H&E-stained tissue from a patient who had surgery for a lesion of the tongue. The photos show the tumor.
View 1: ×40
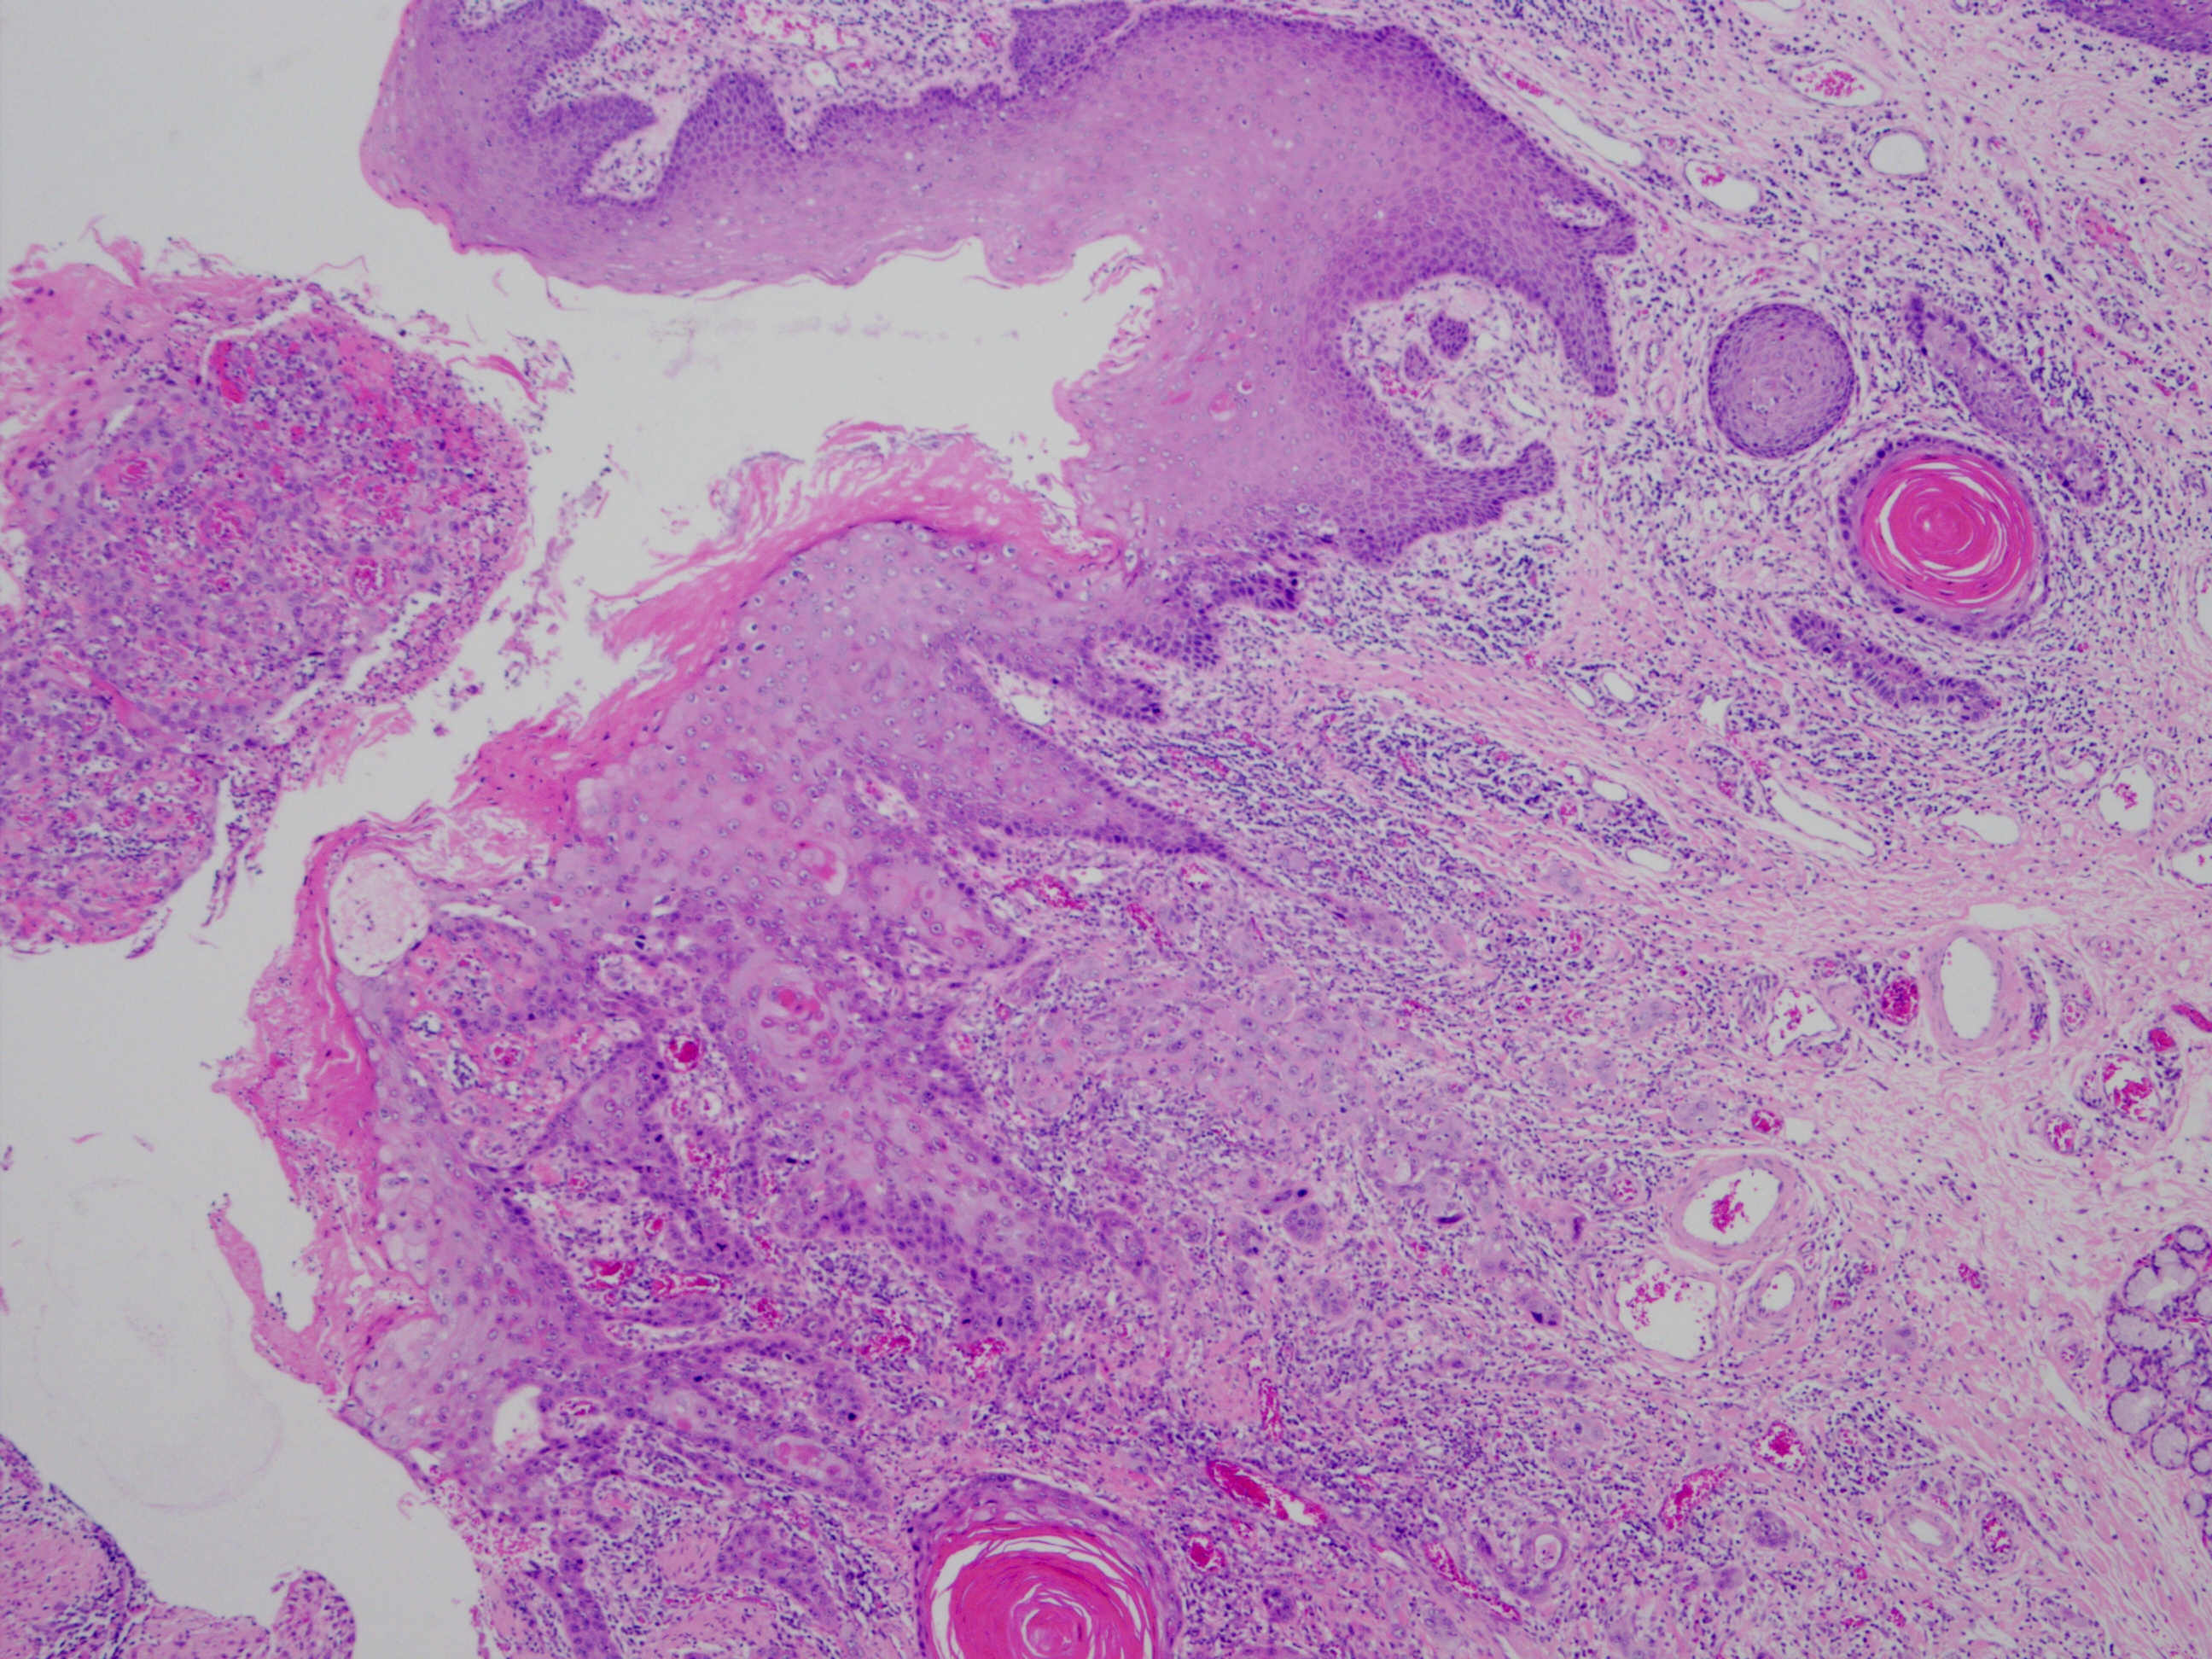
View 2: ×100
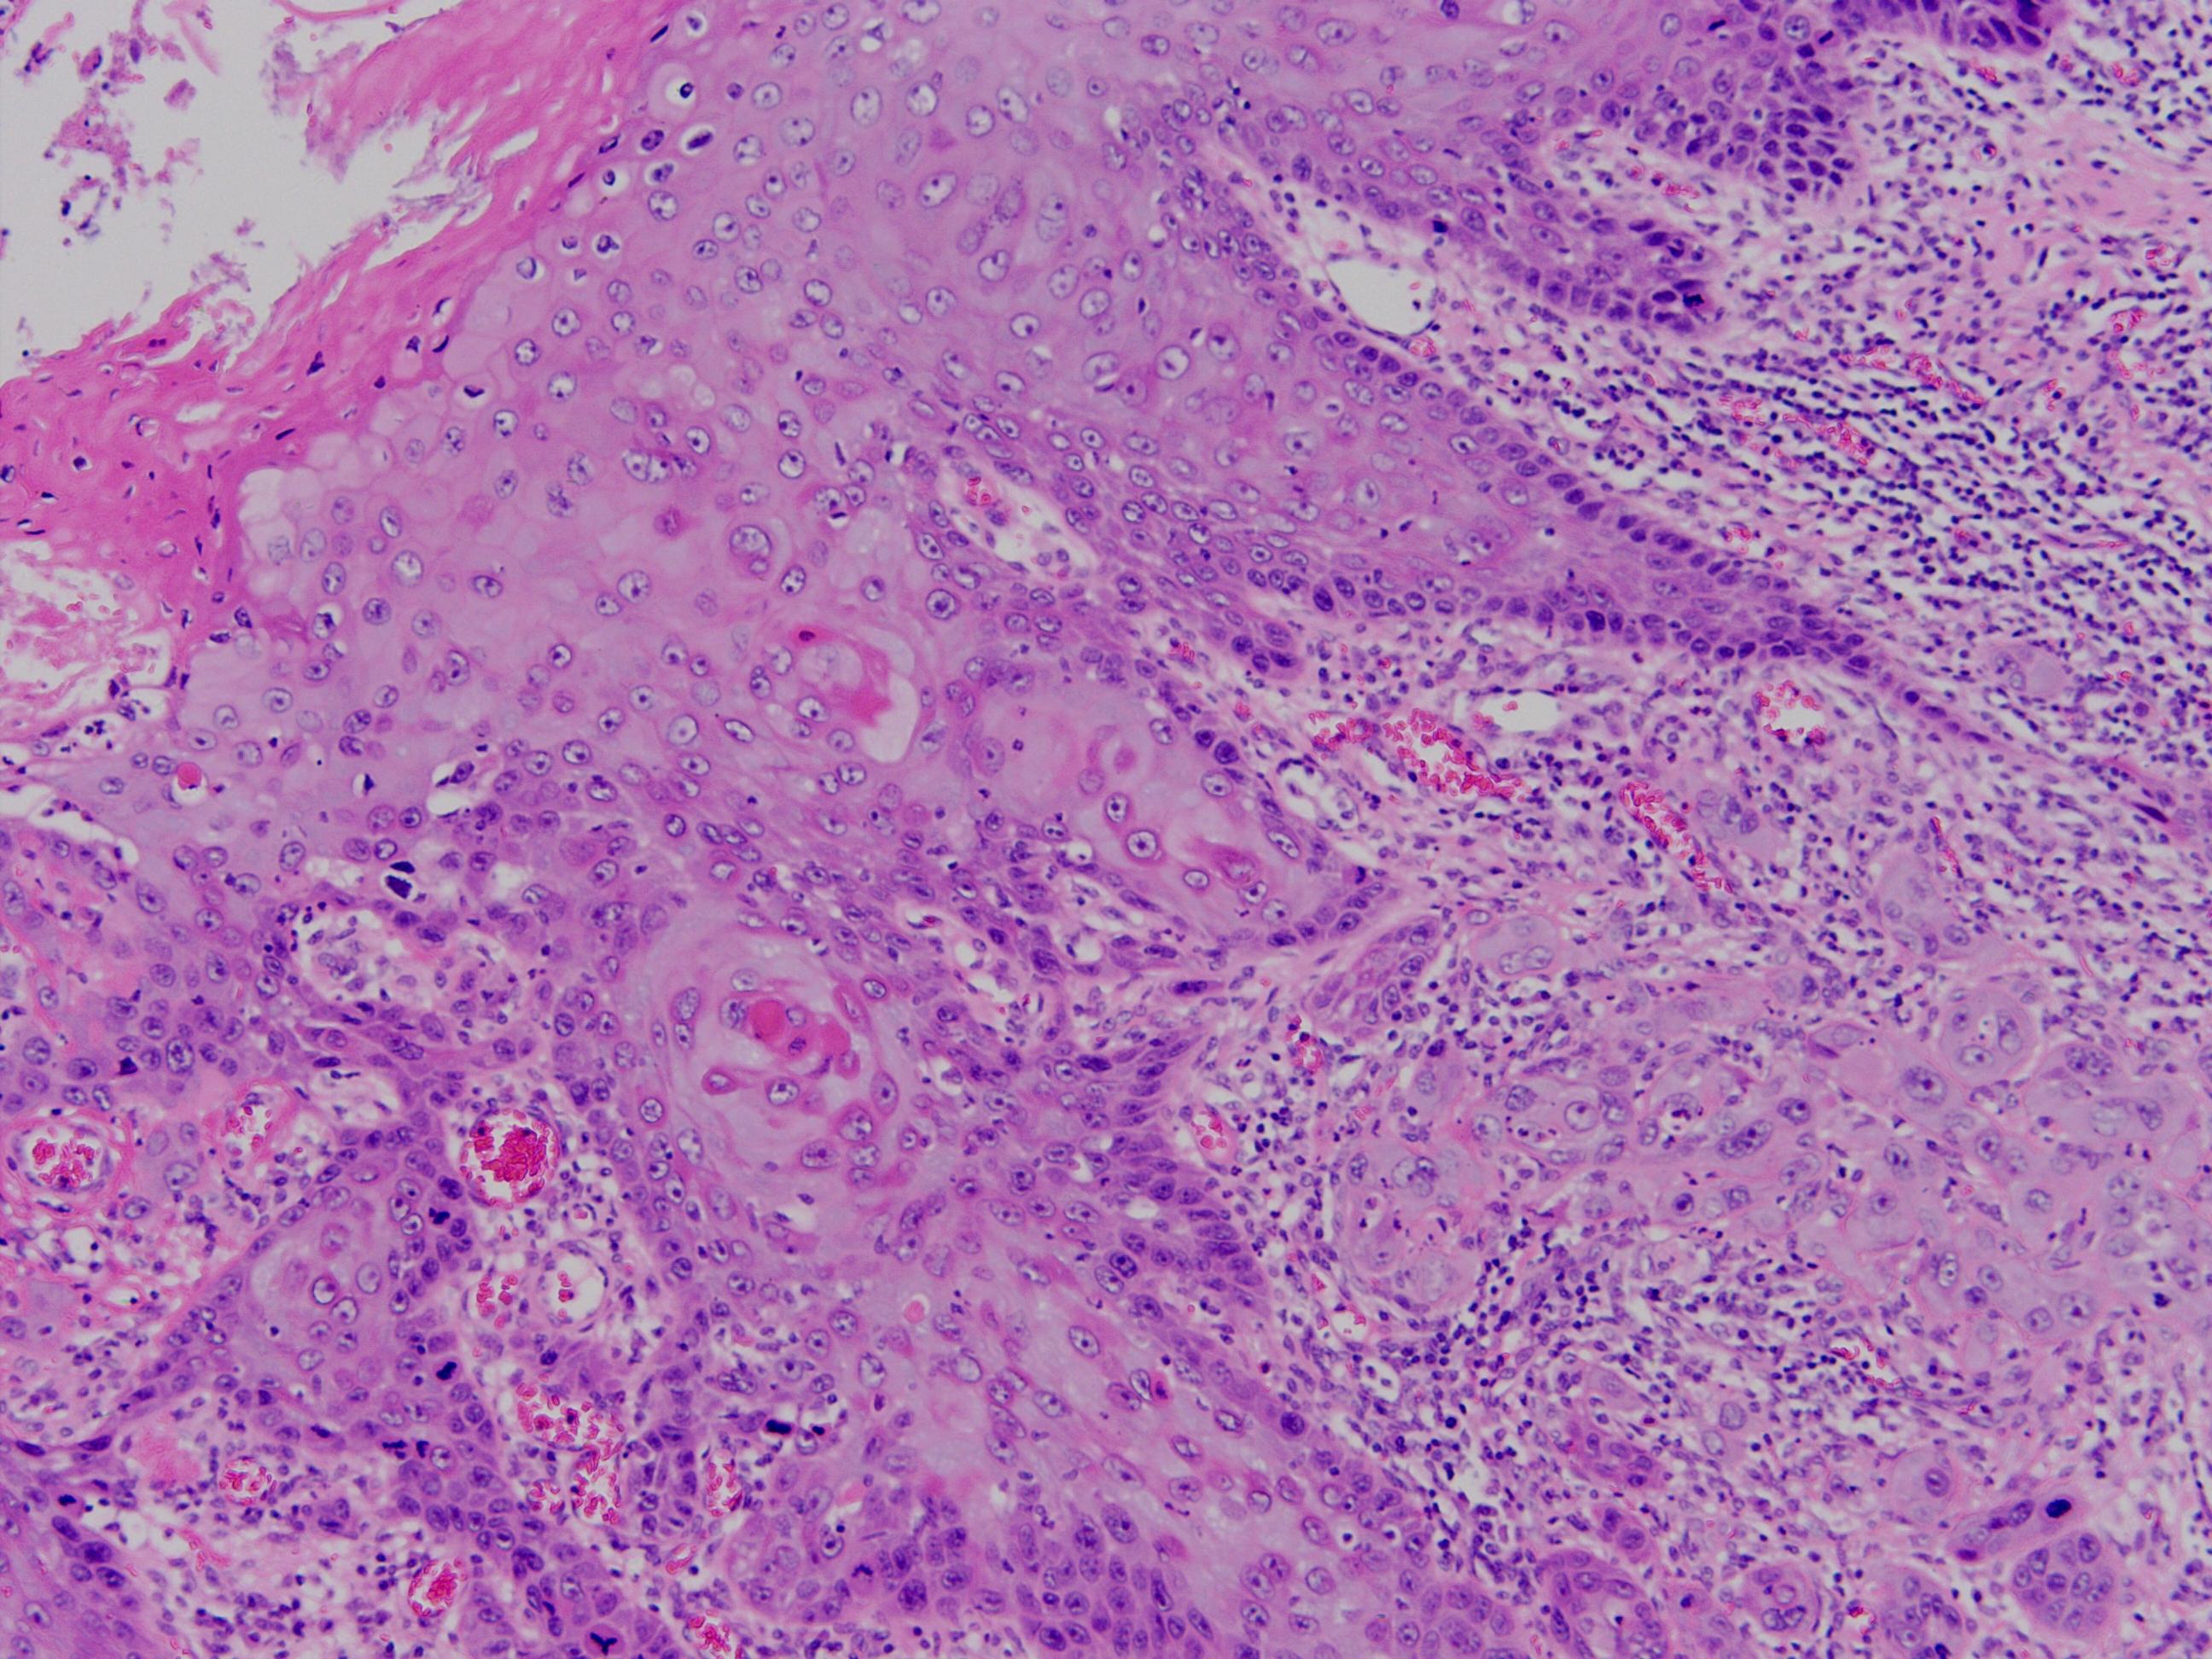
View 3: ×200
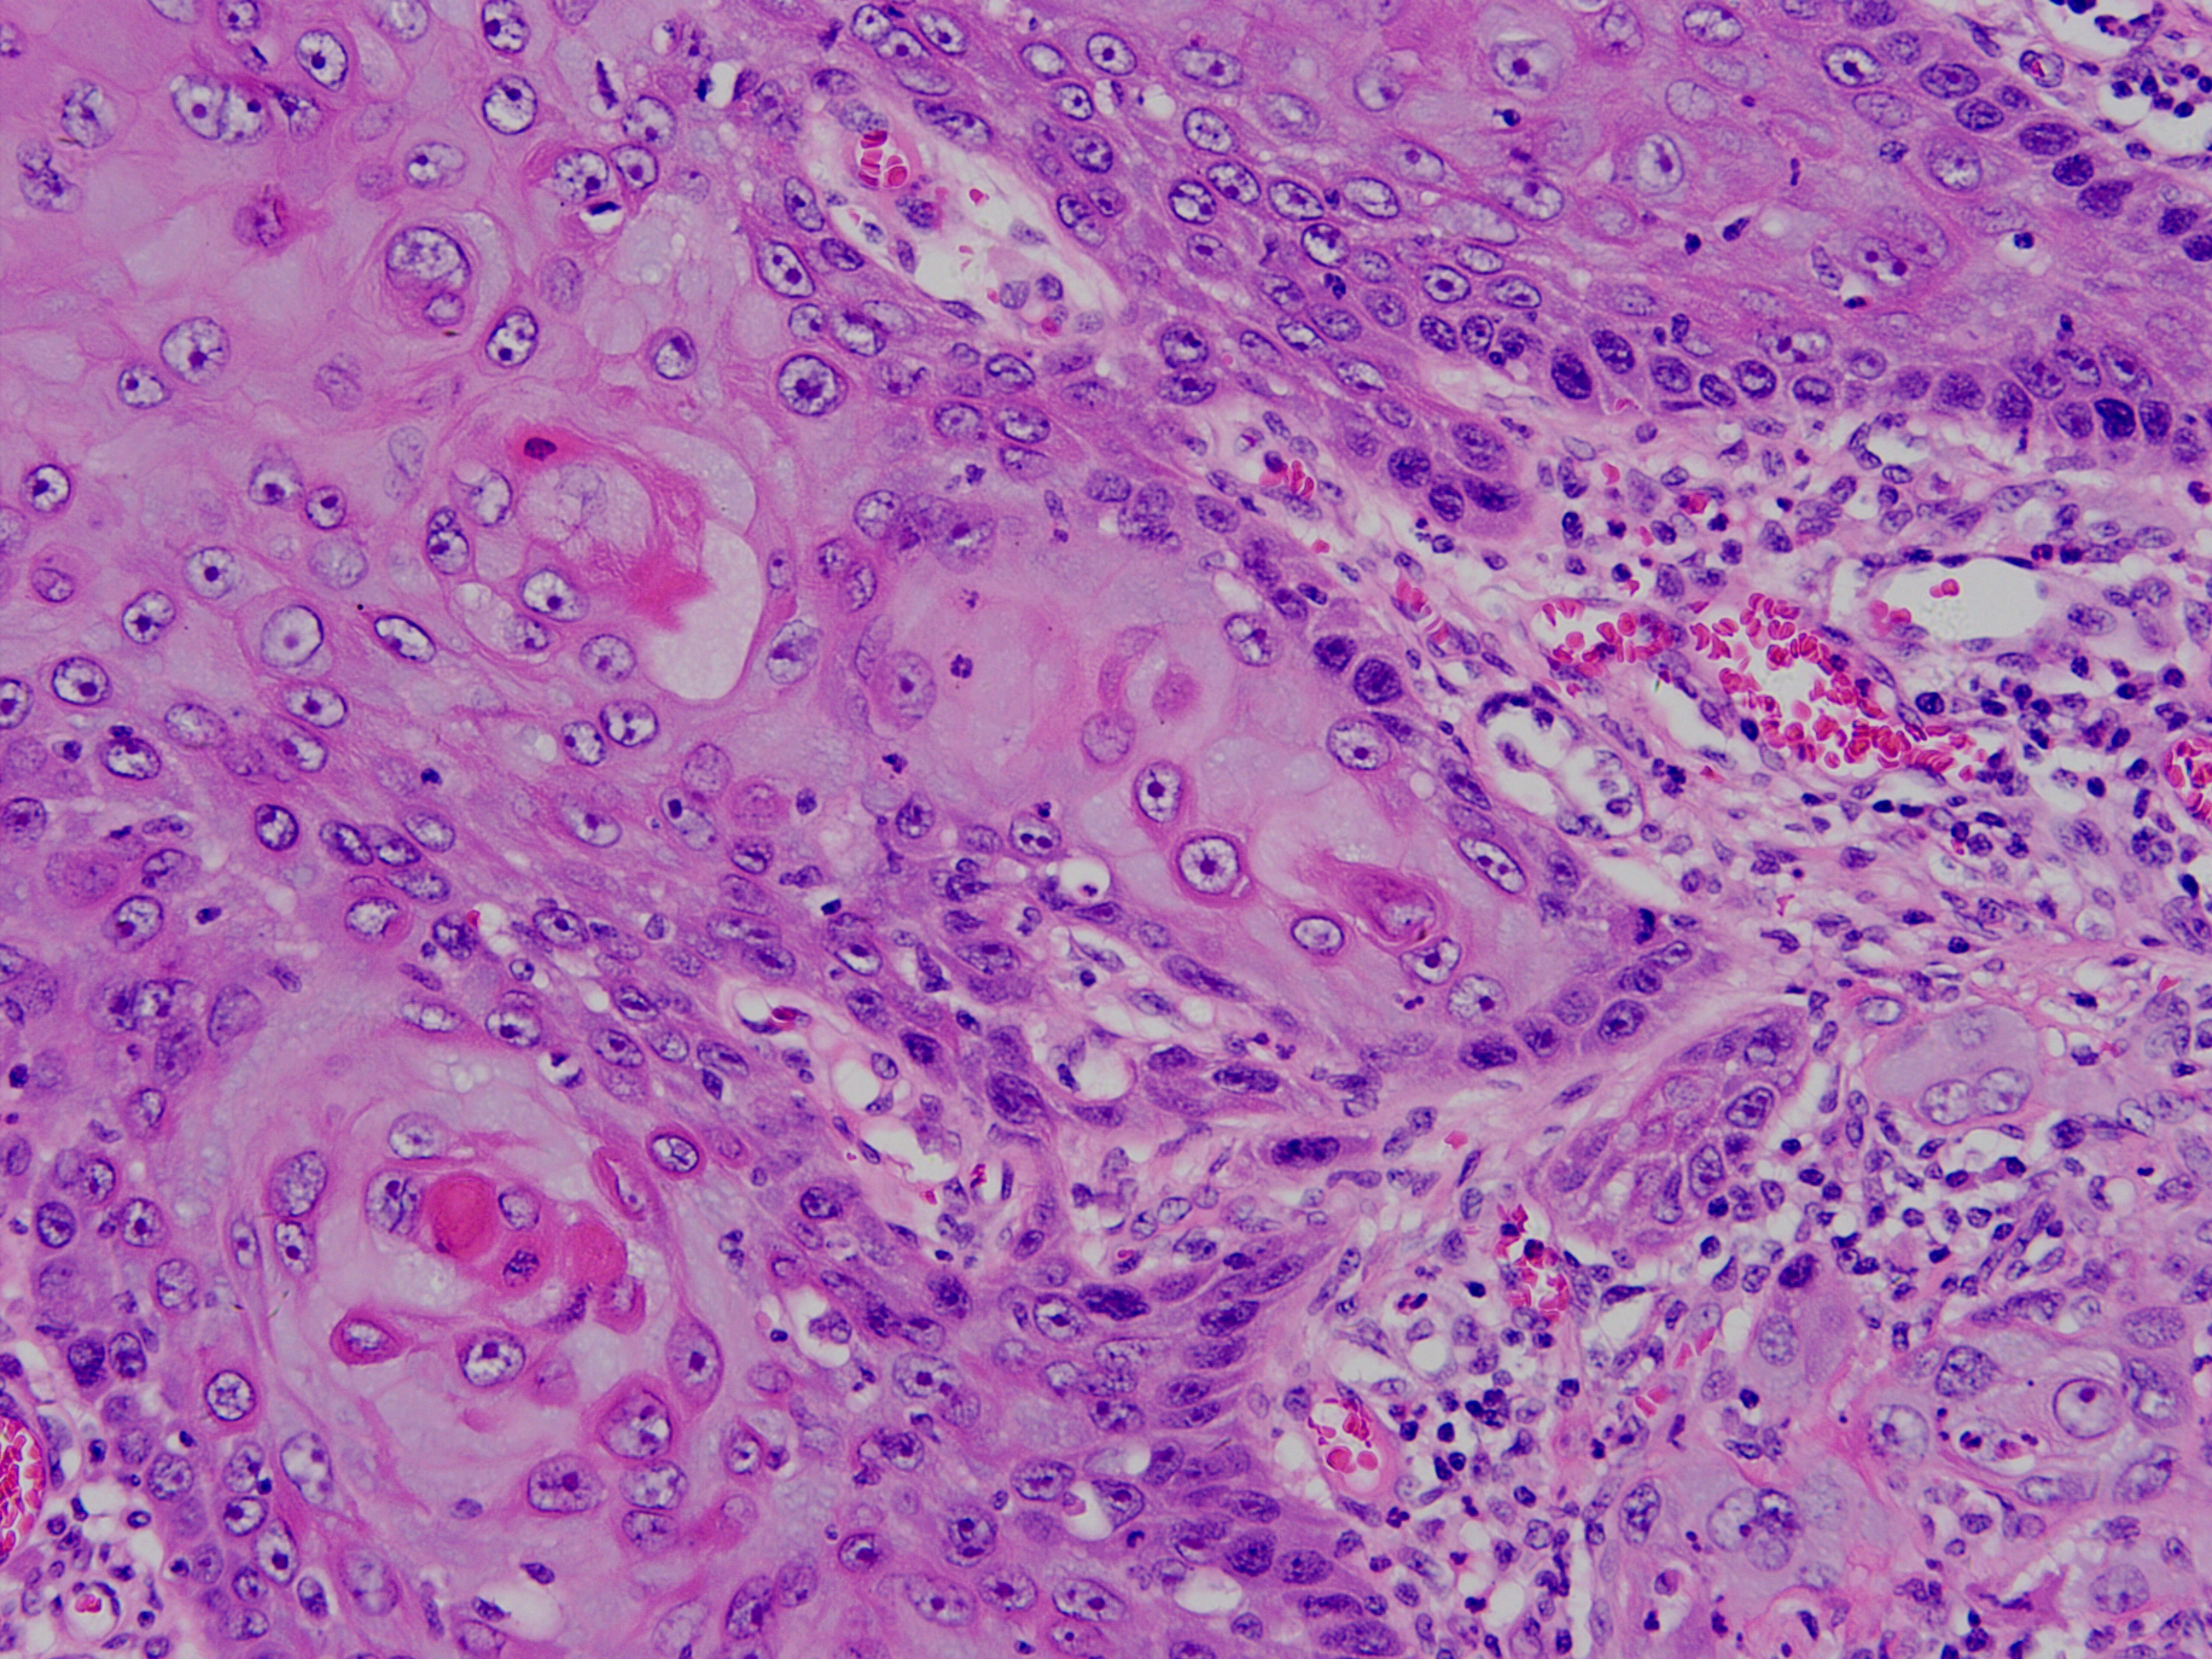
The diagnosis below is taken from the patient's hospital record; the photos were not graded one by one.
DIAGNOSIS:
Moderately differentiated squamous cell carcinoma (G2).